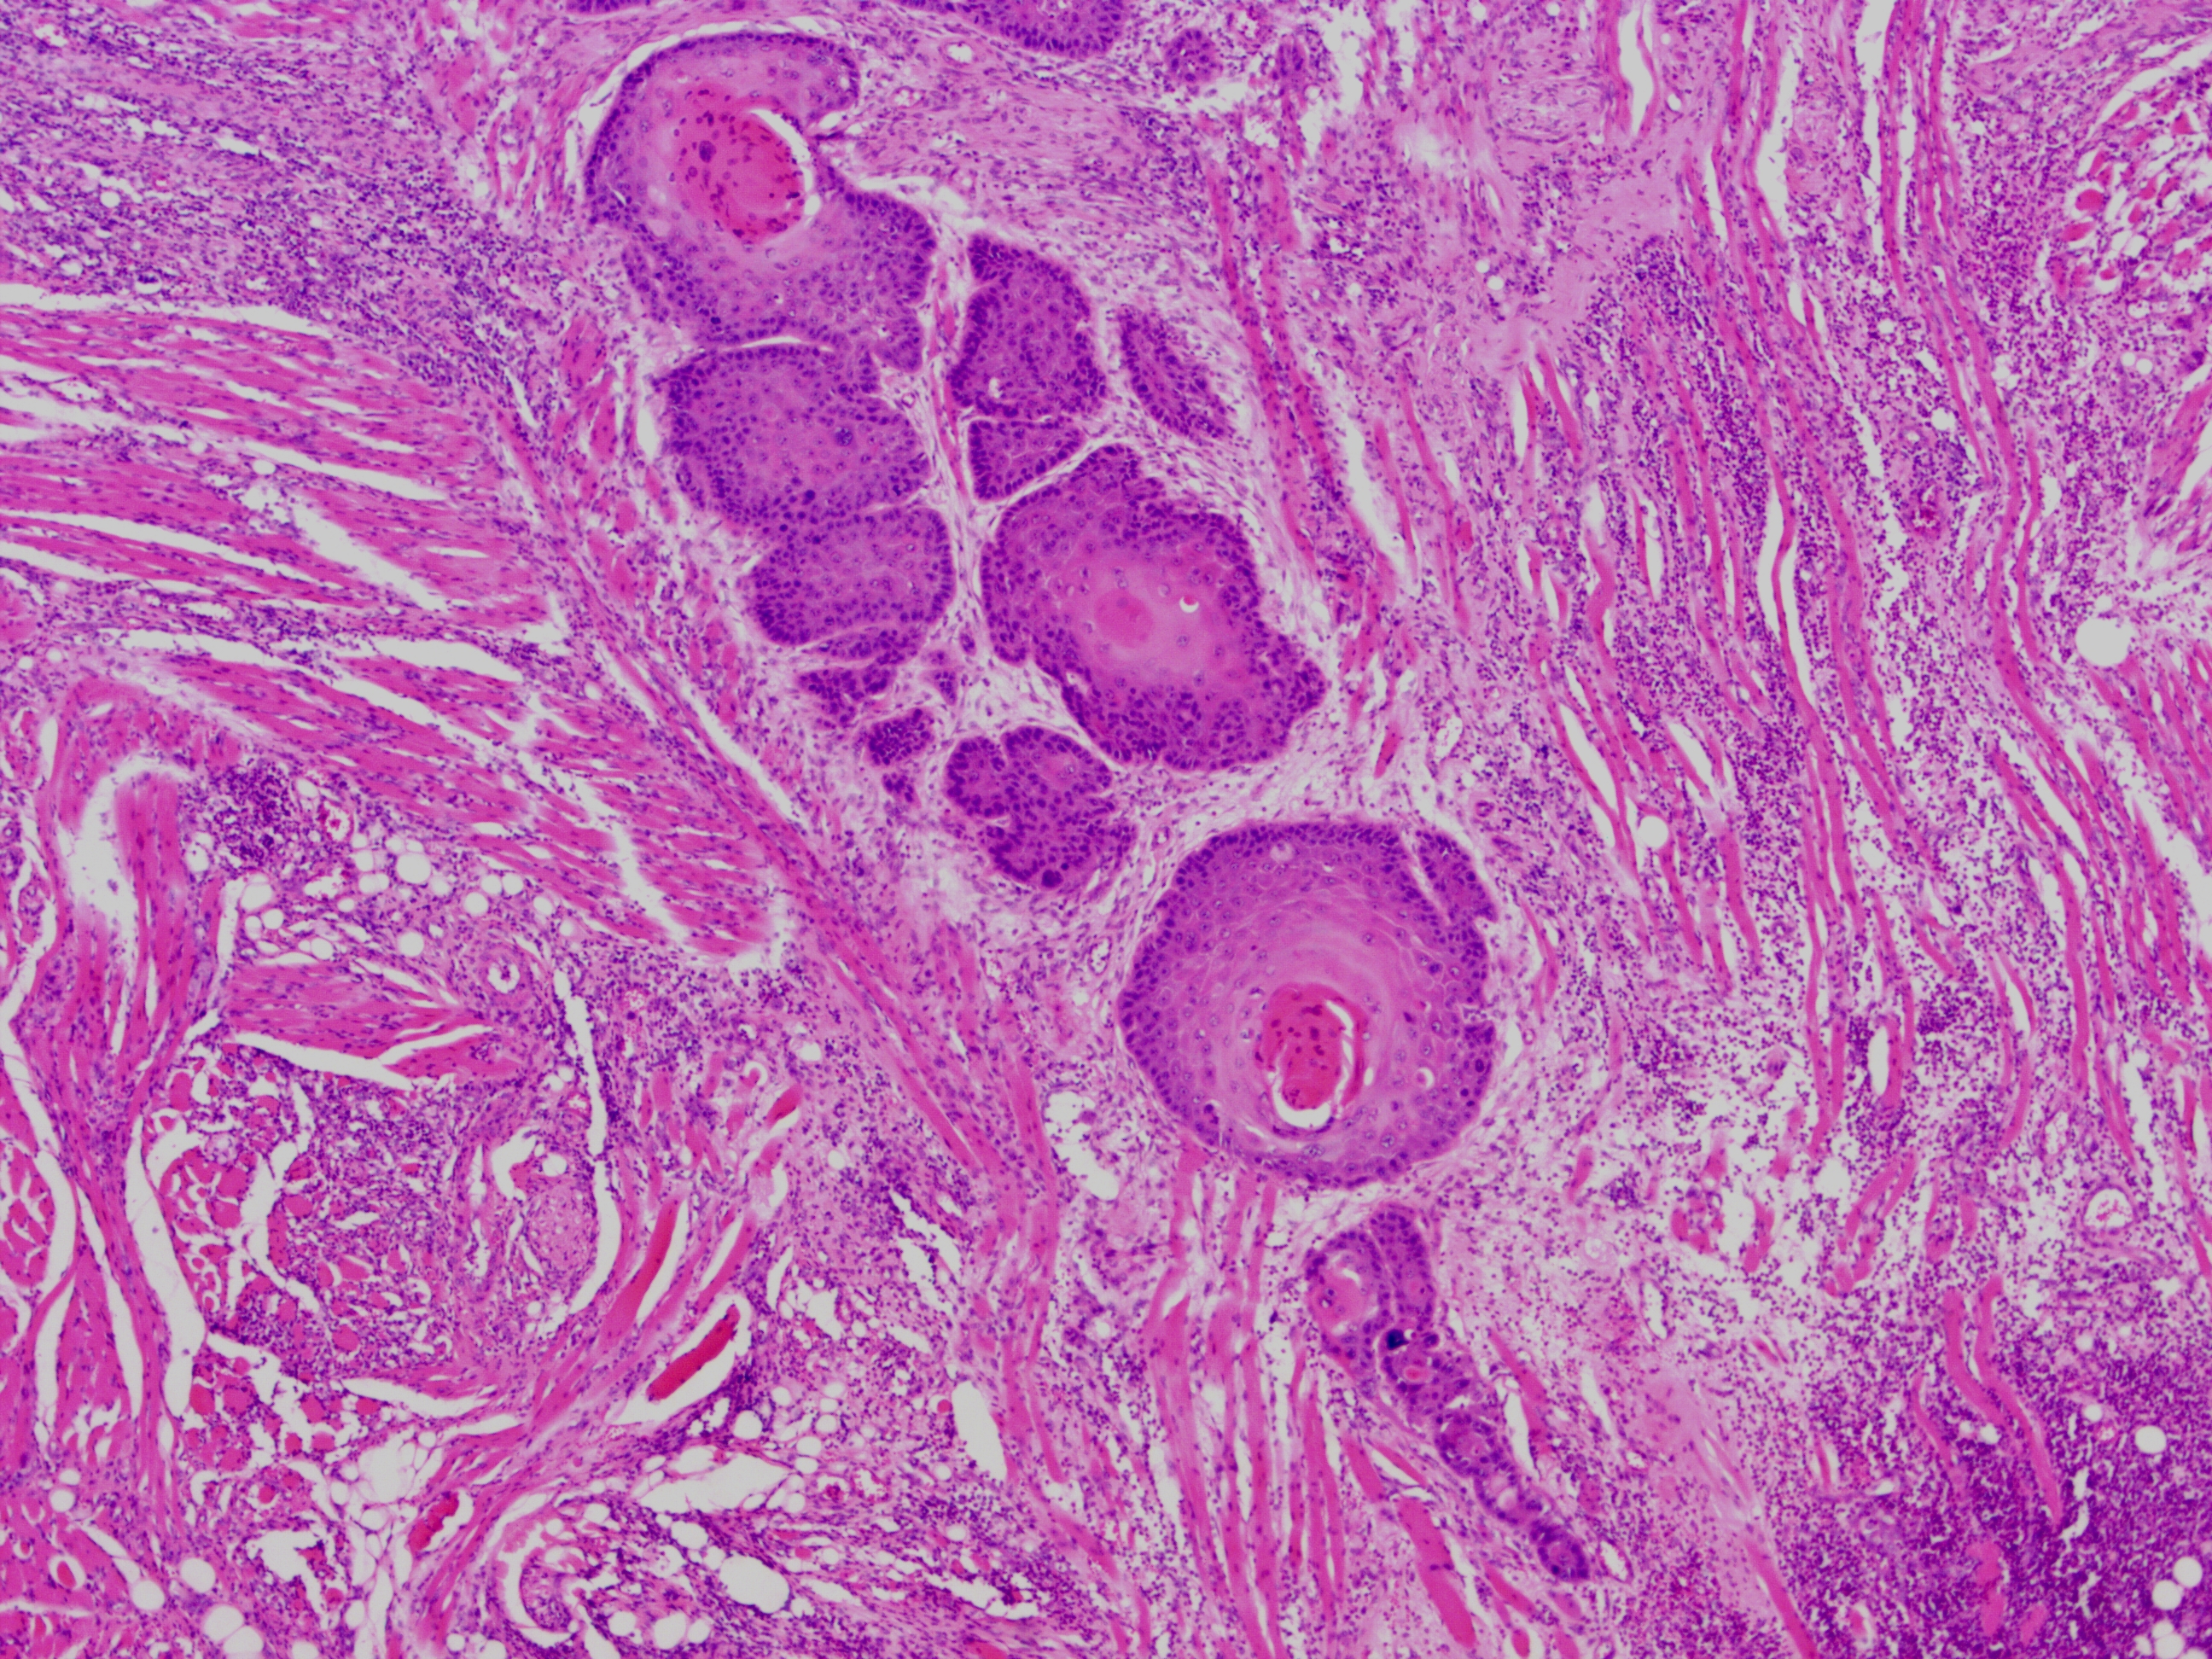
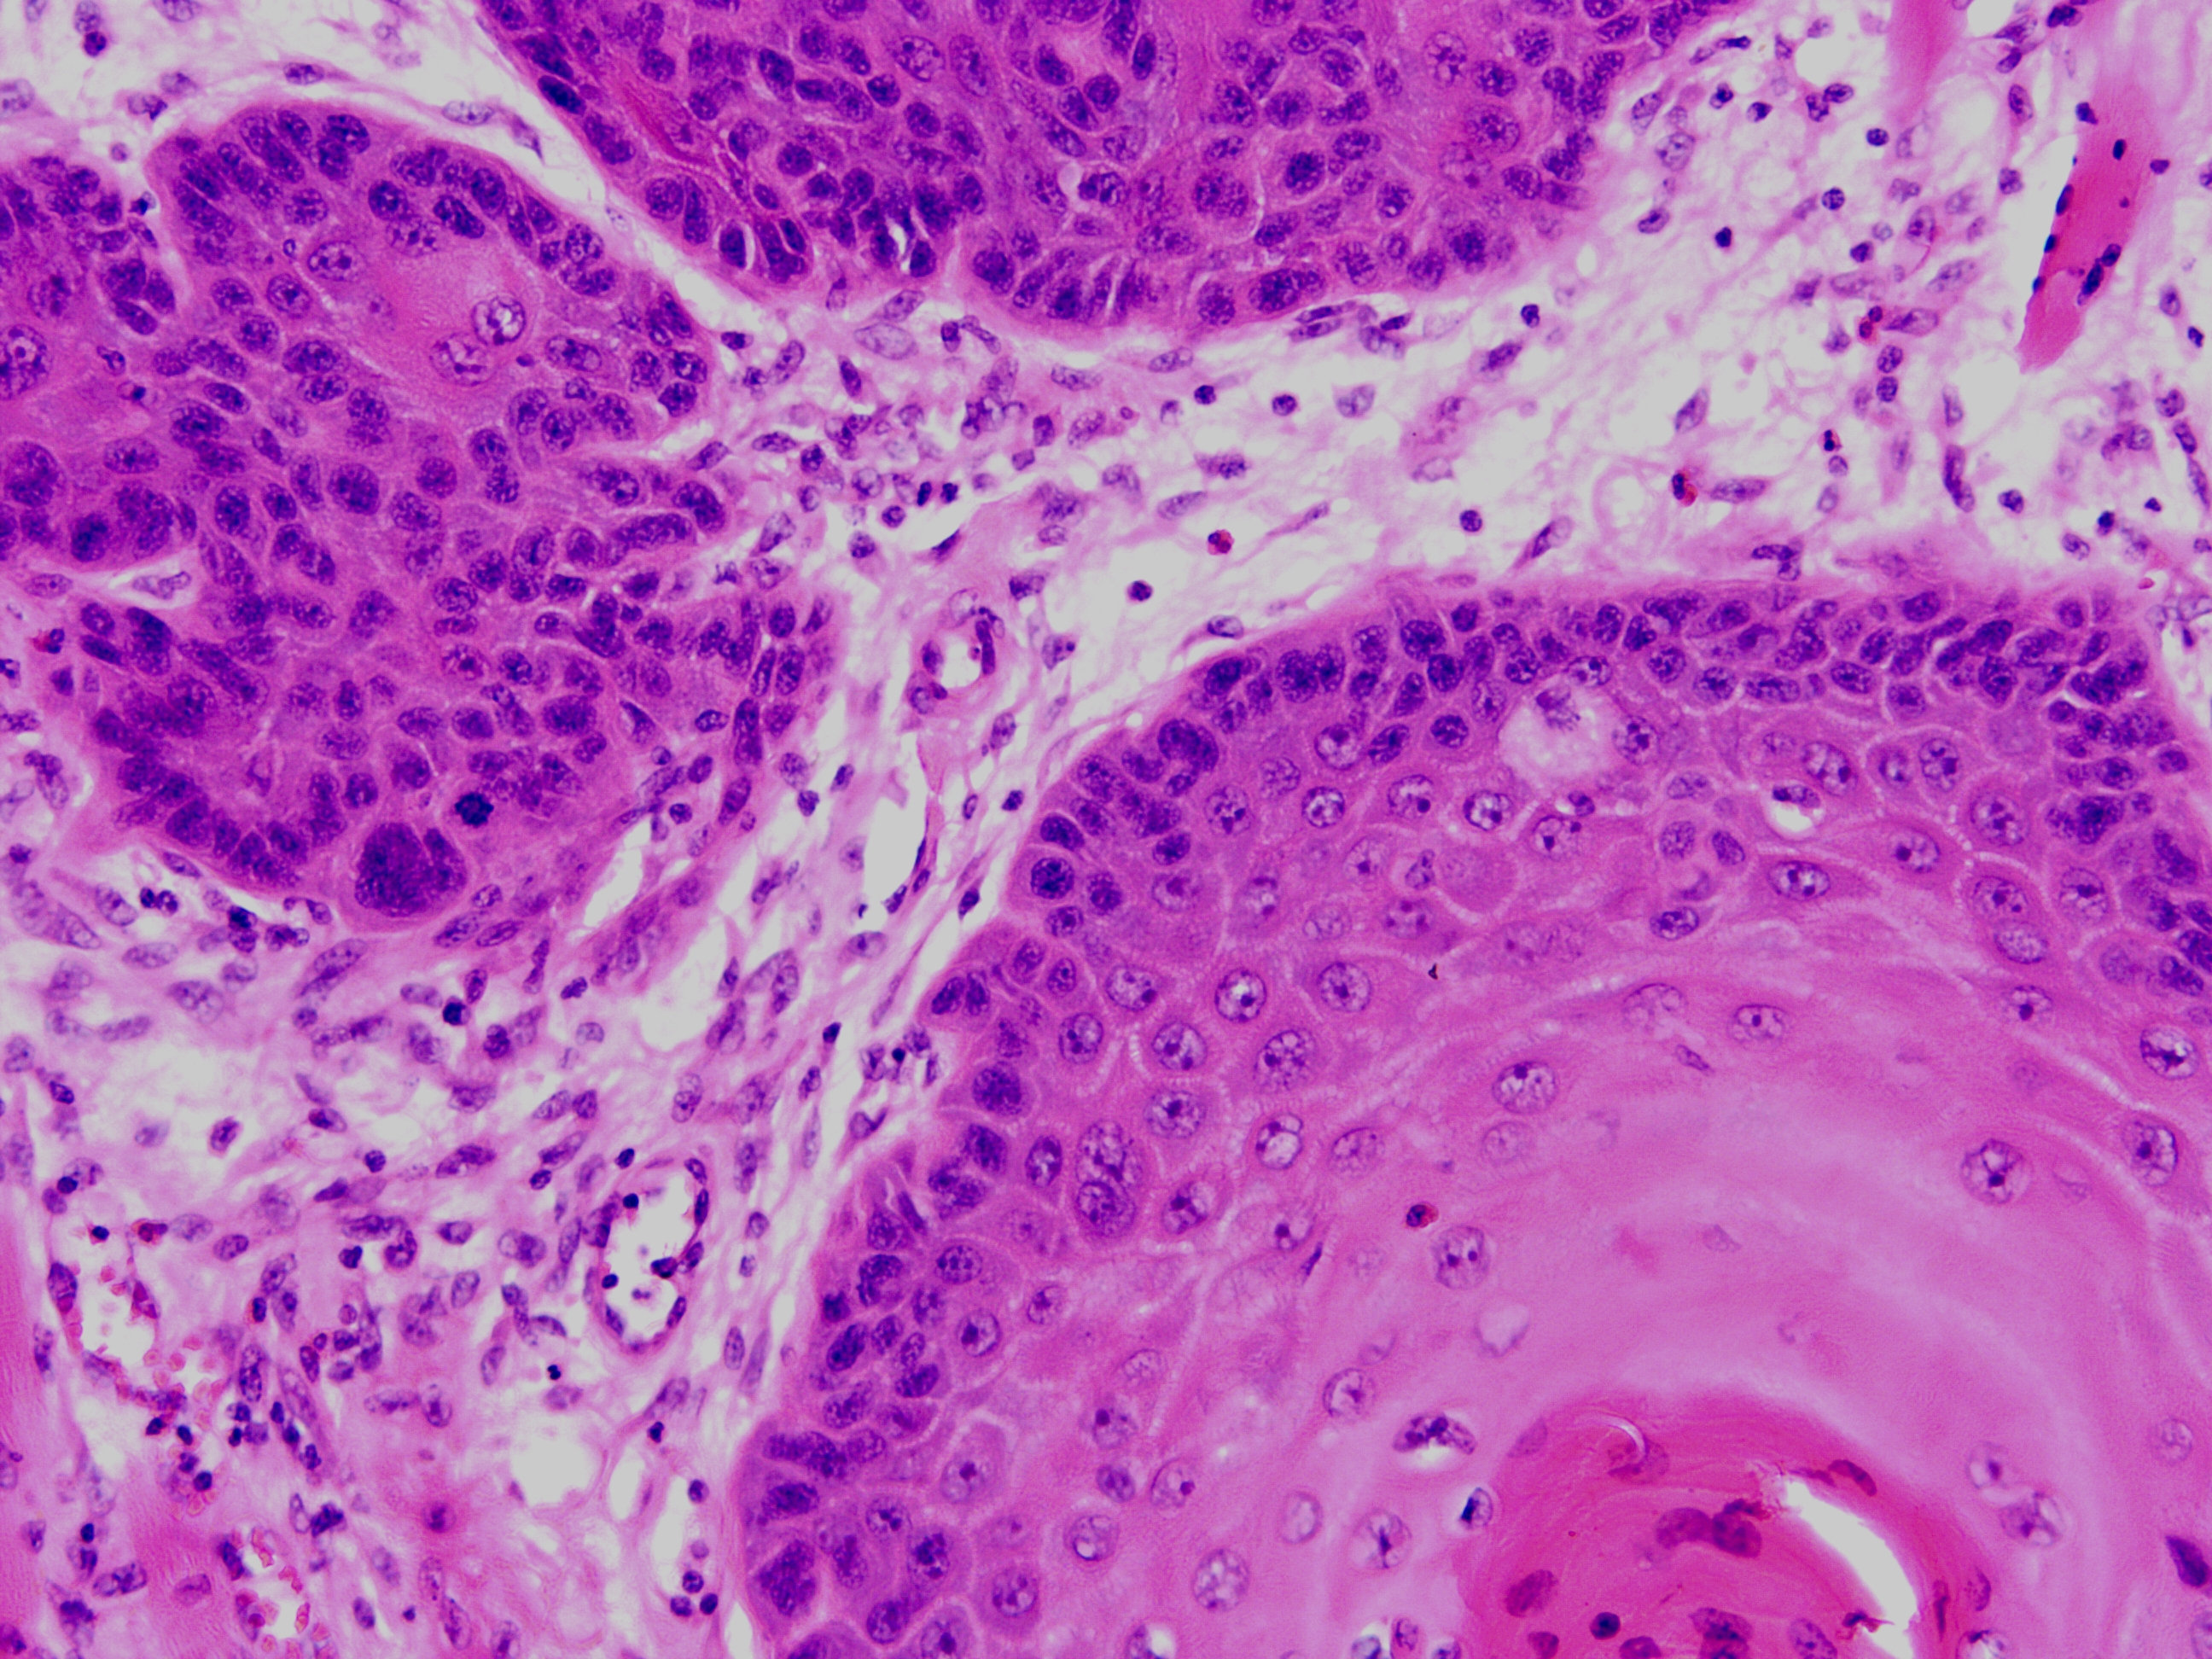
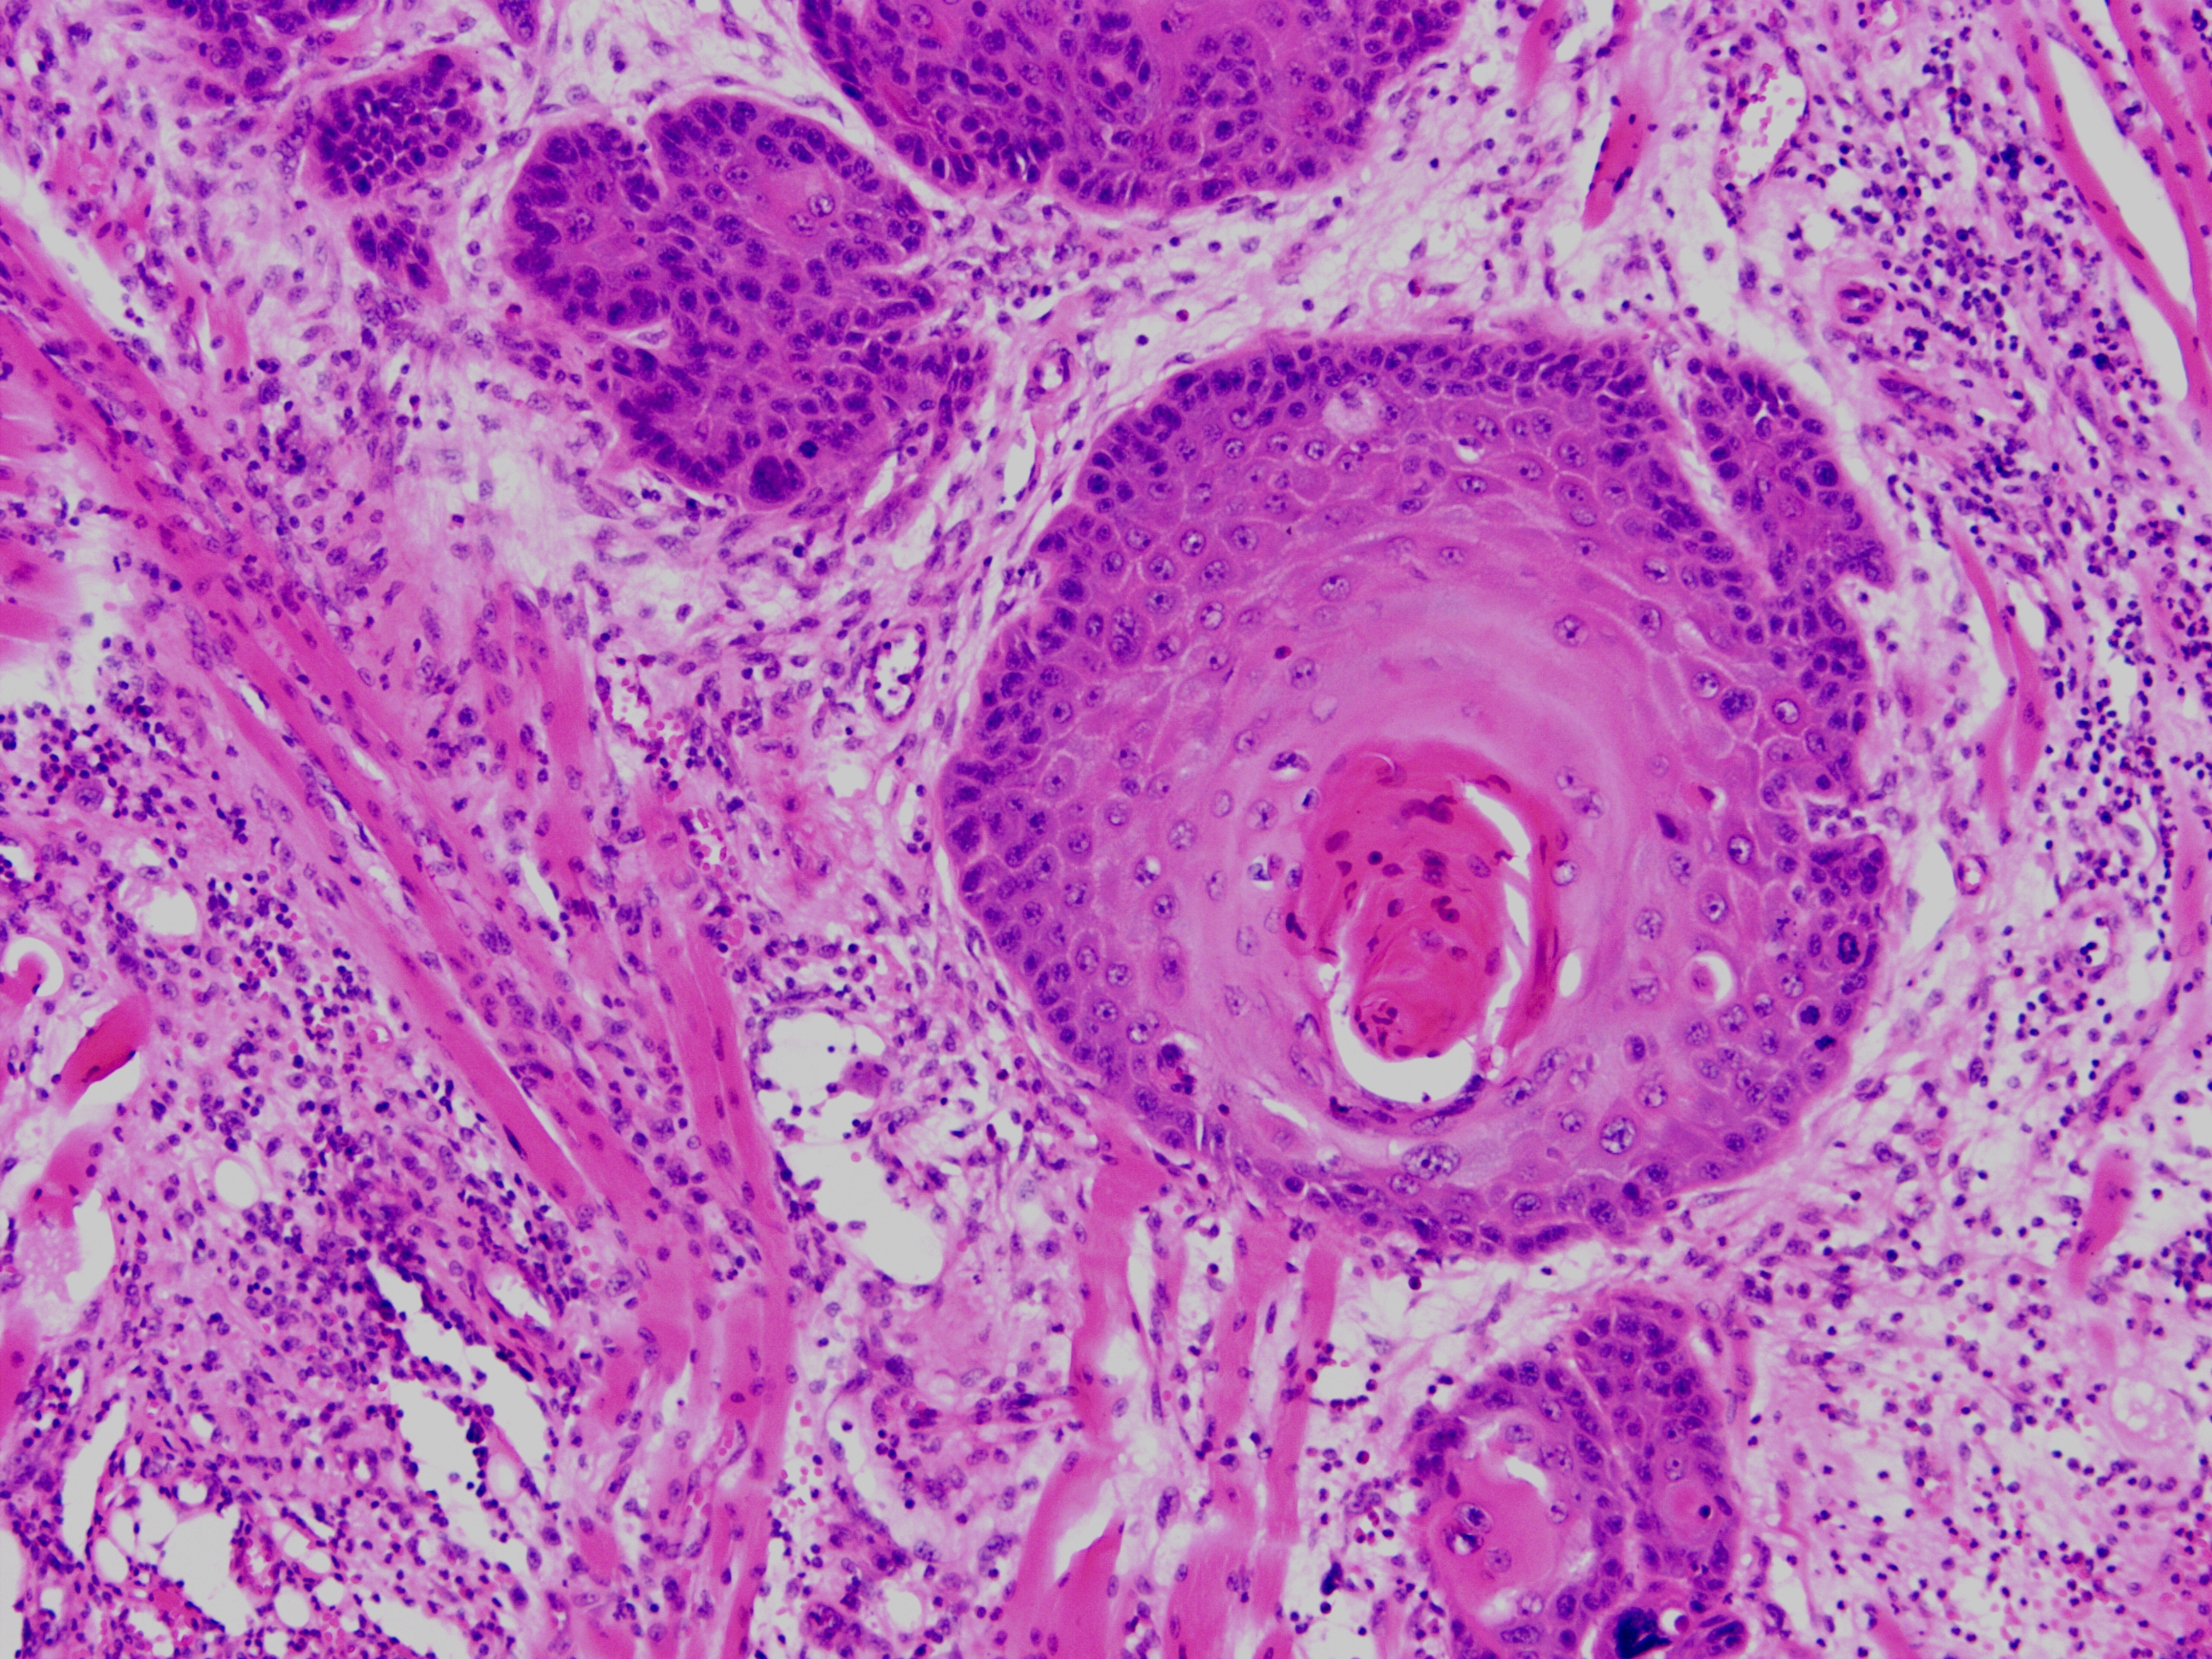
Three microscope photos using 4x, 20x and 10x objectives, in that order: a lesion removed from the tongue, stained with H&E, showing the lesion.
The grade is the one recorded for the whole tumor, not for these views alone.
The recorded diagnosis is well differentiated oral squamous cell carcinoma.